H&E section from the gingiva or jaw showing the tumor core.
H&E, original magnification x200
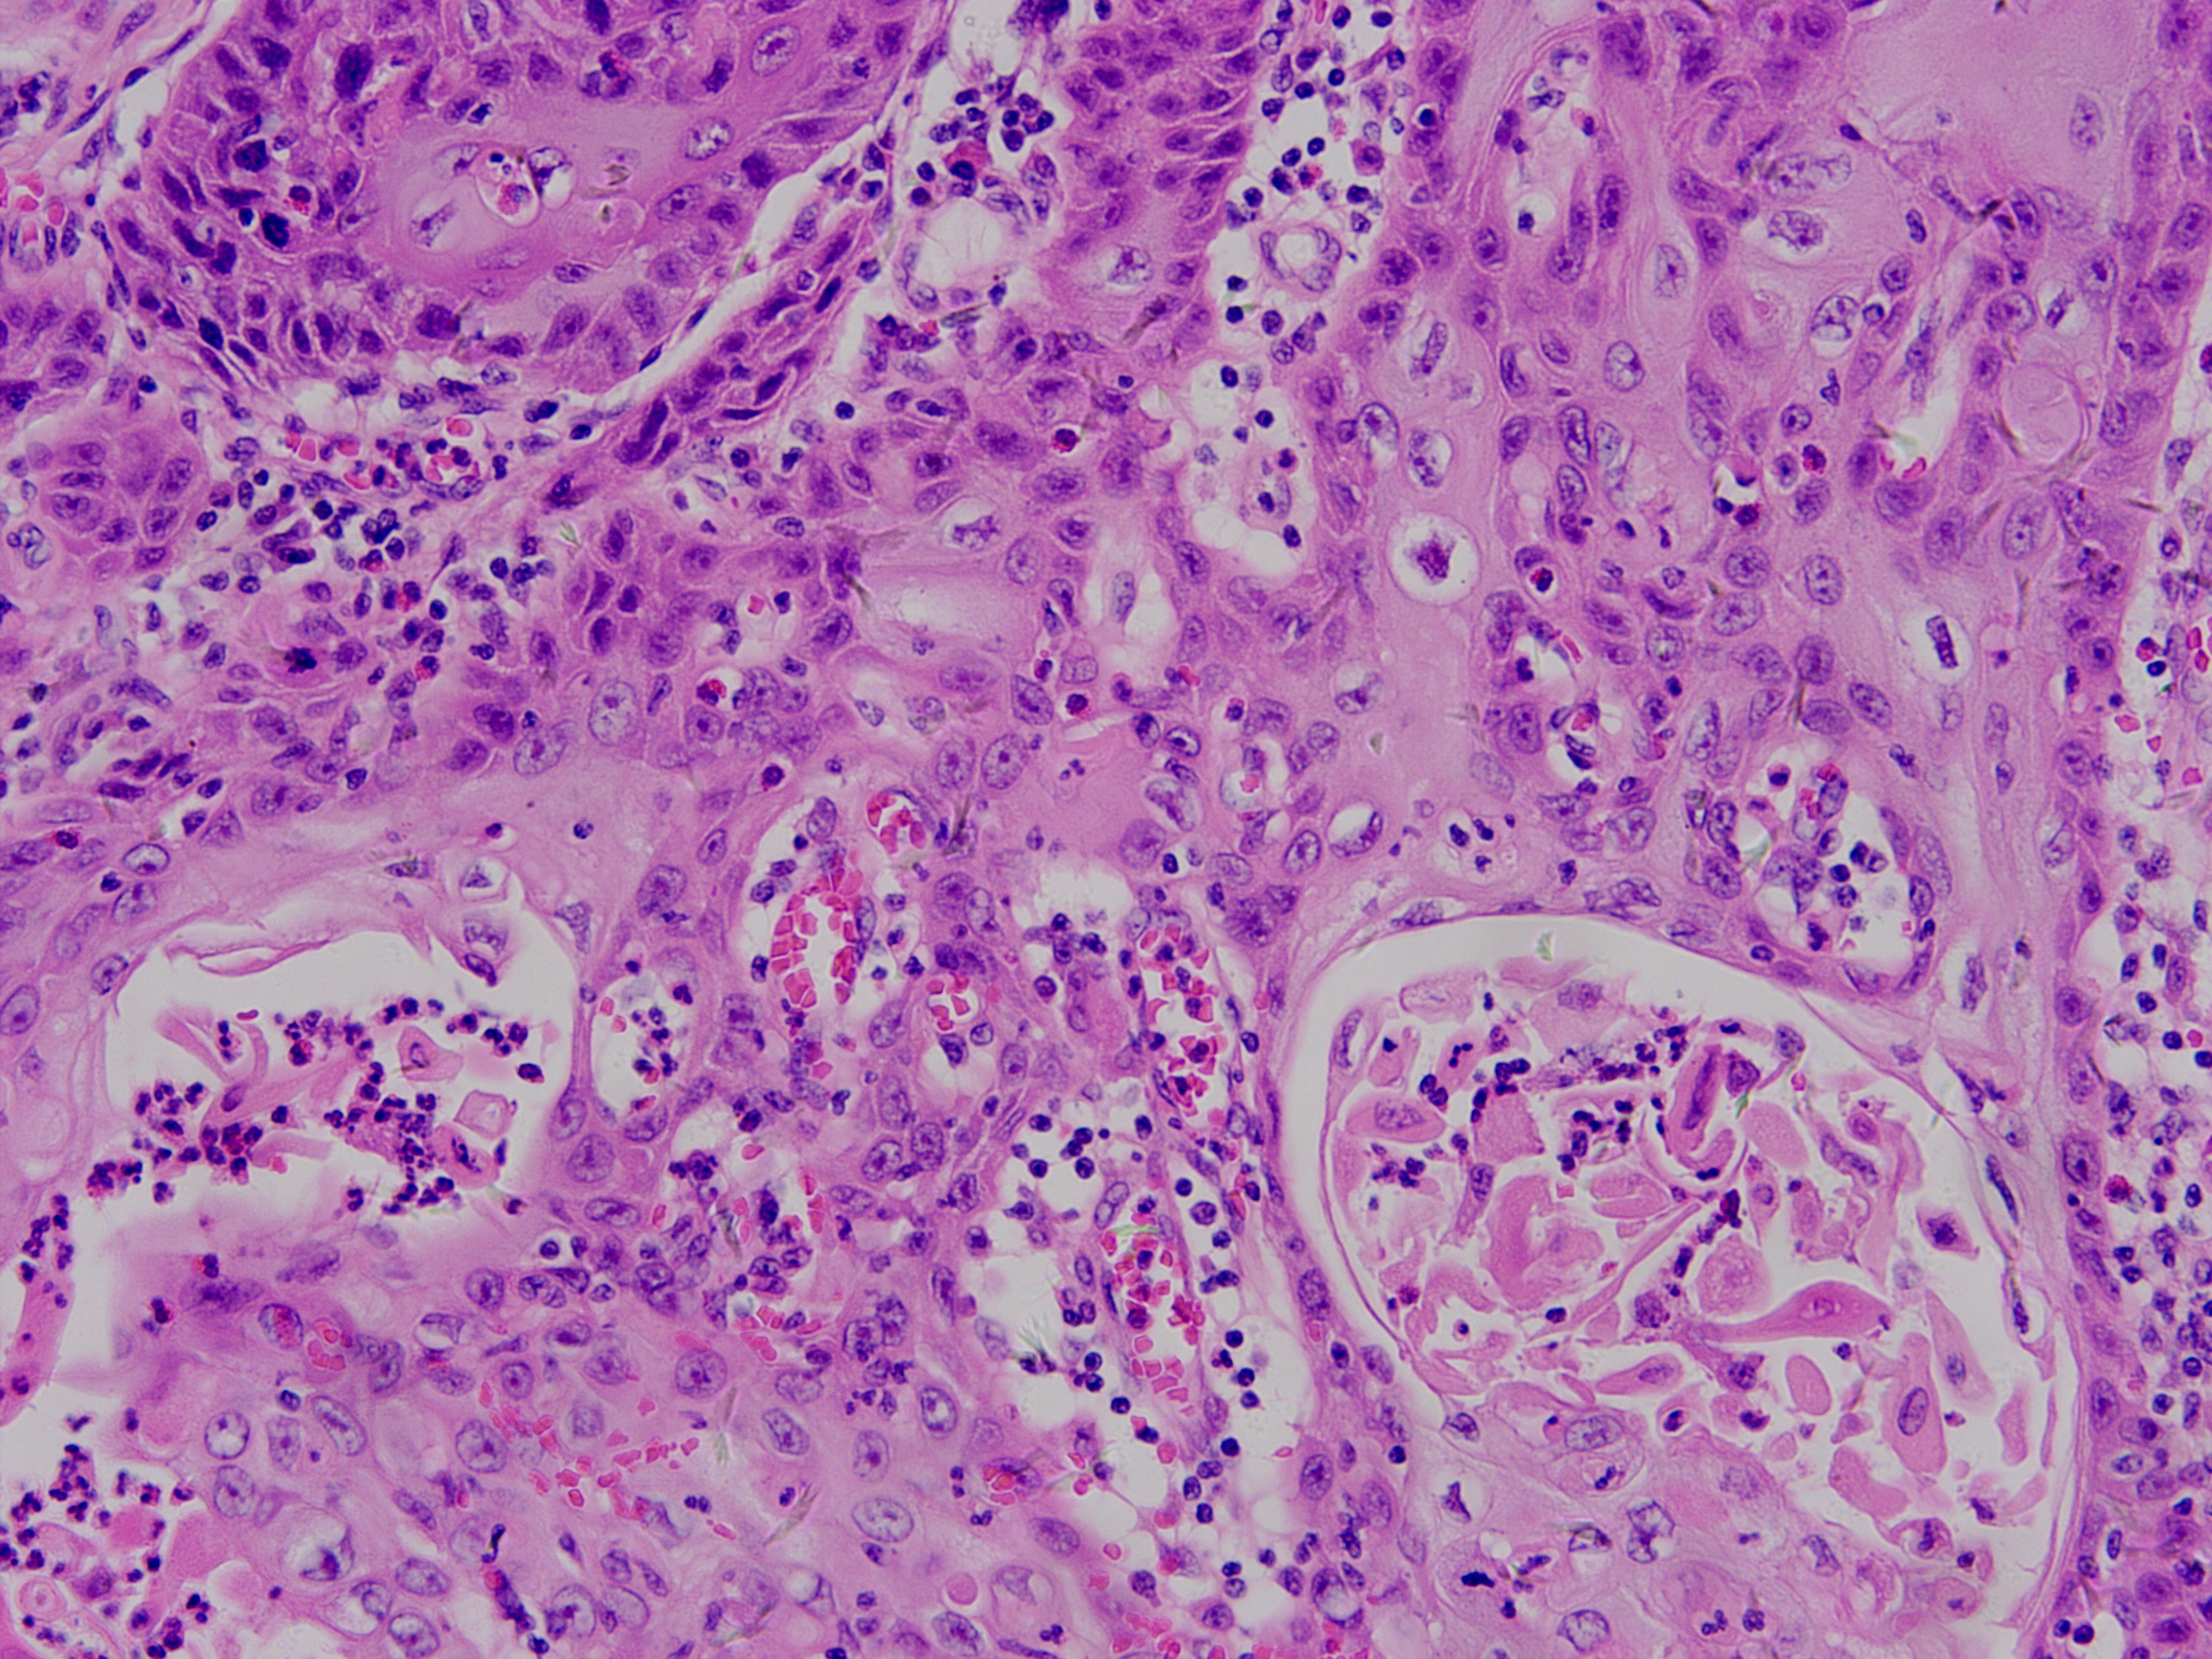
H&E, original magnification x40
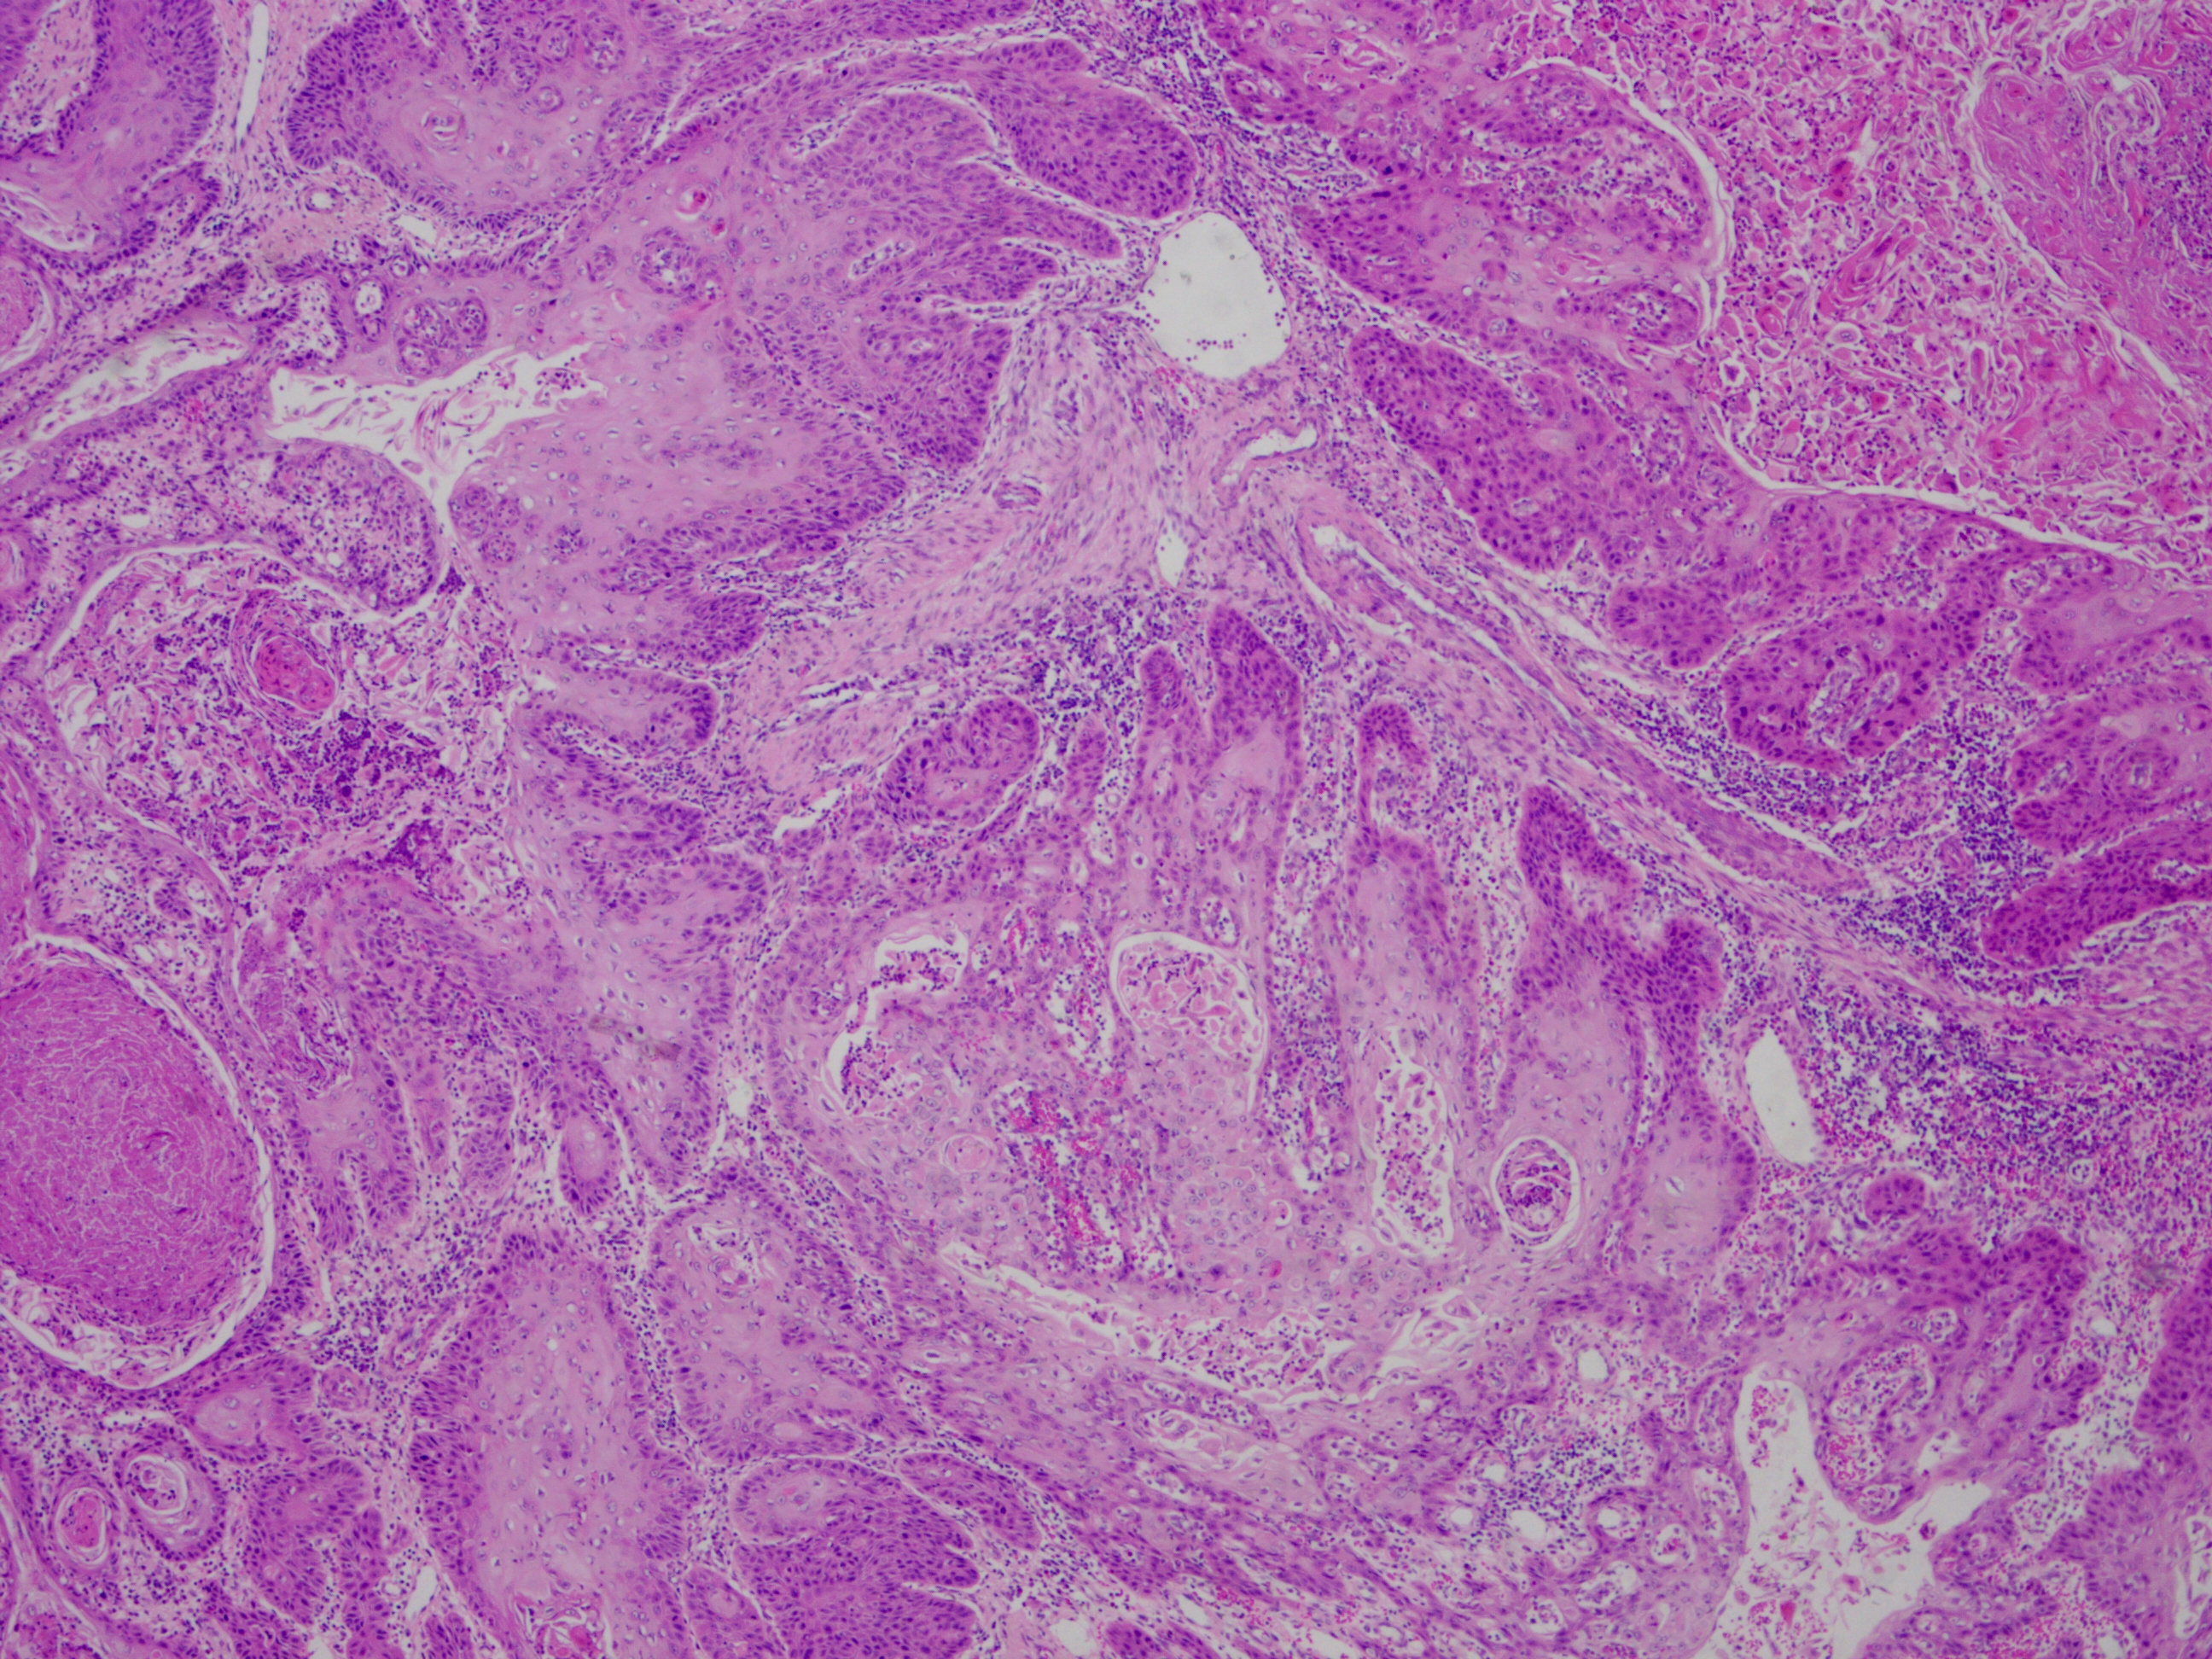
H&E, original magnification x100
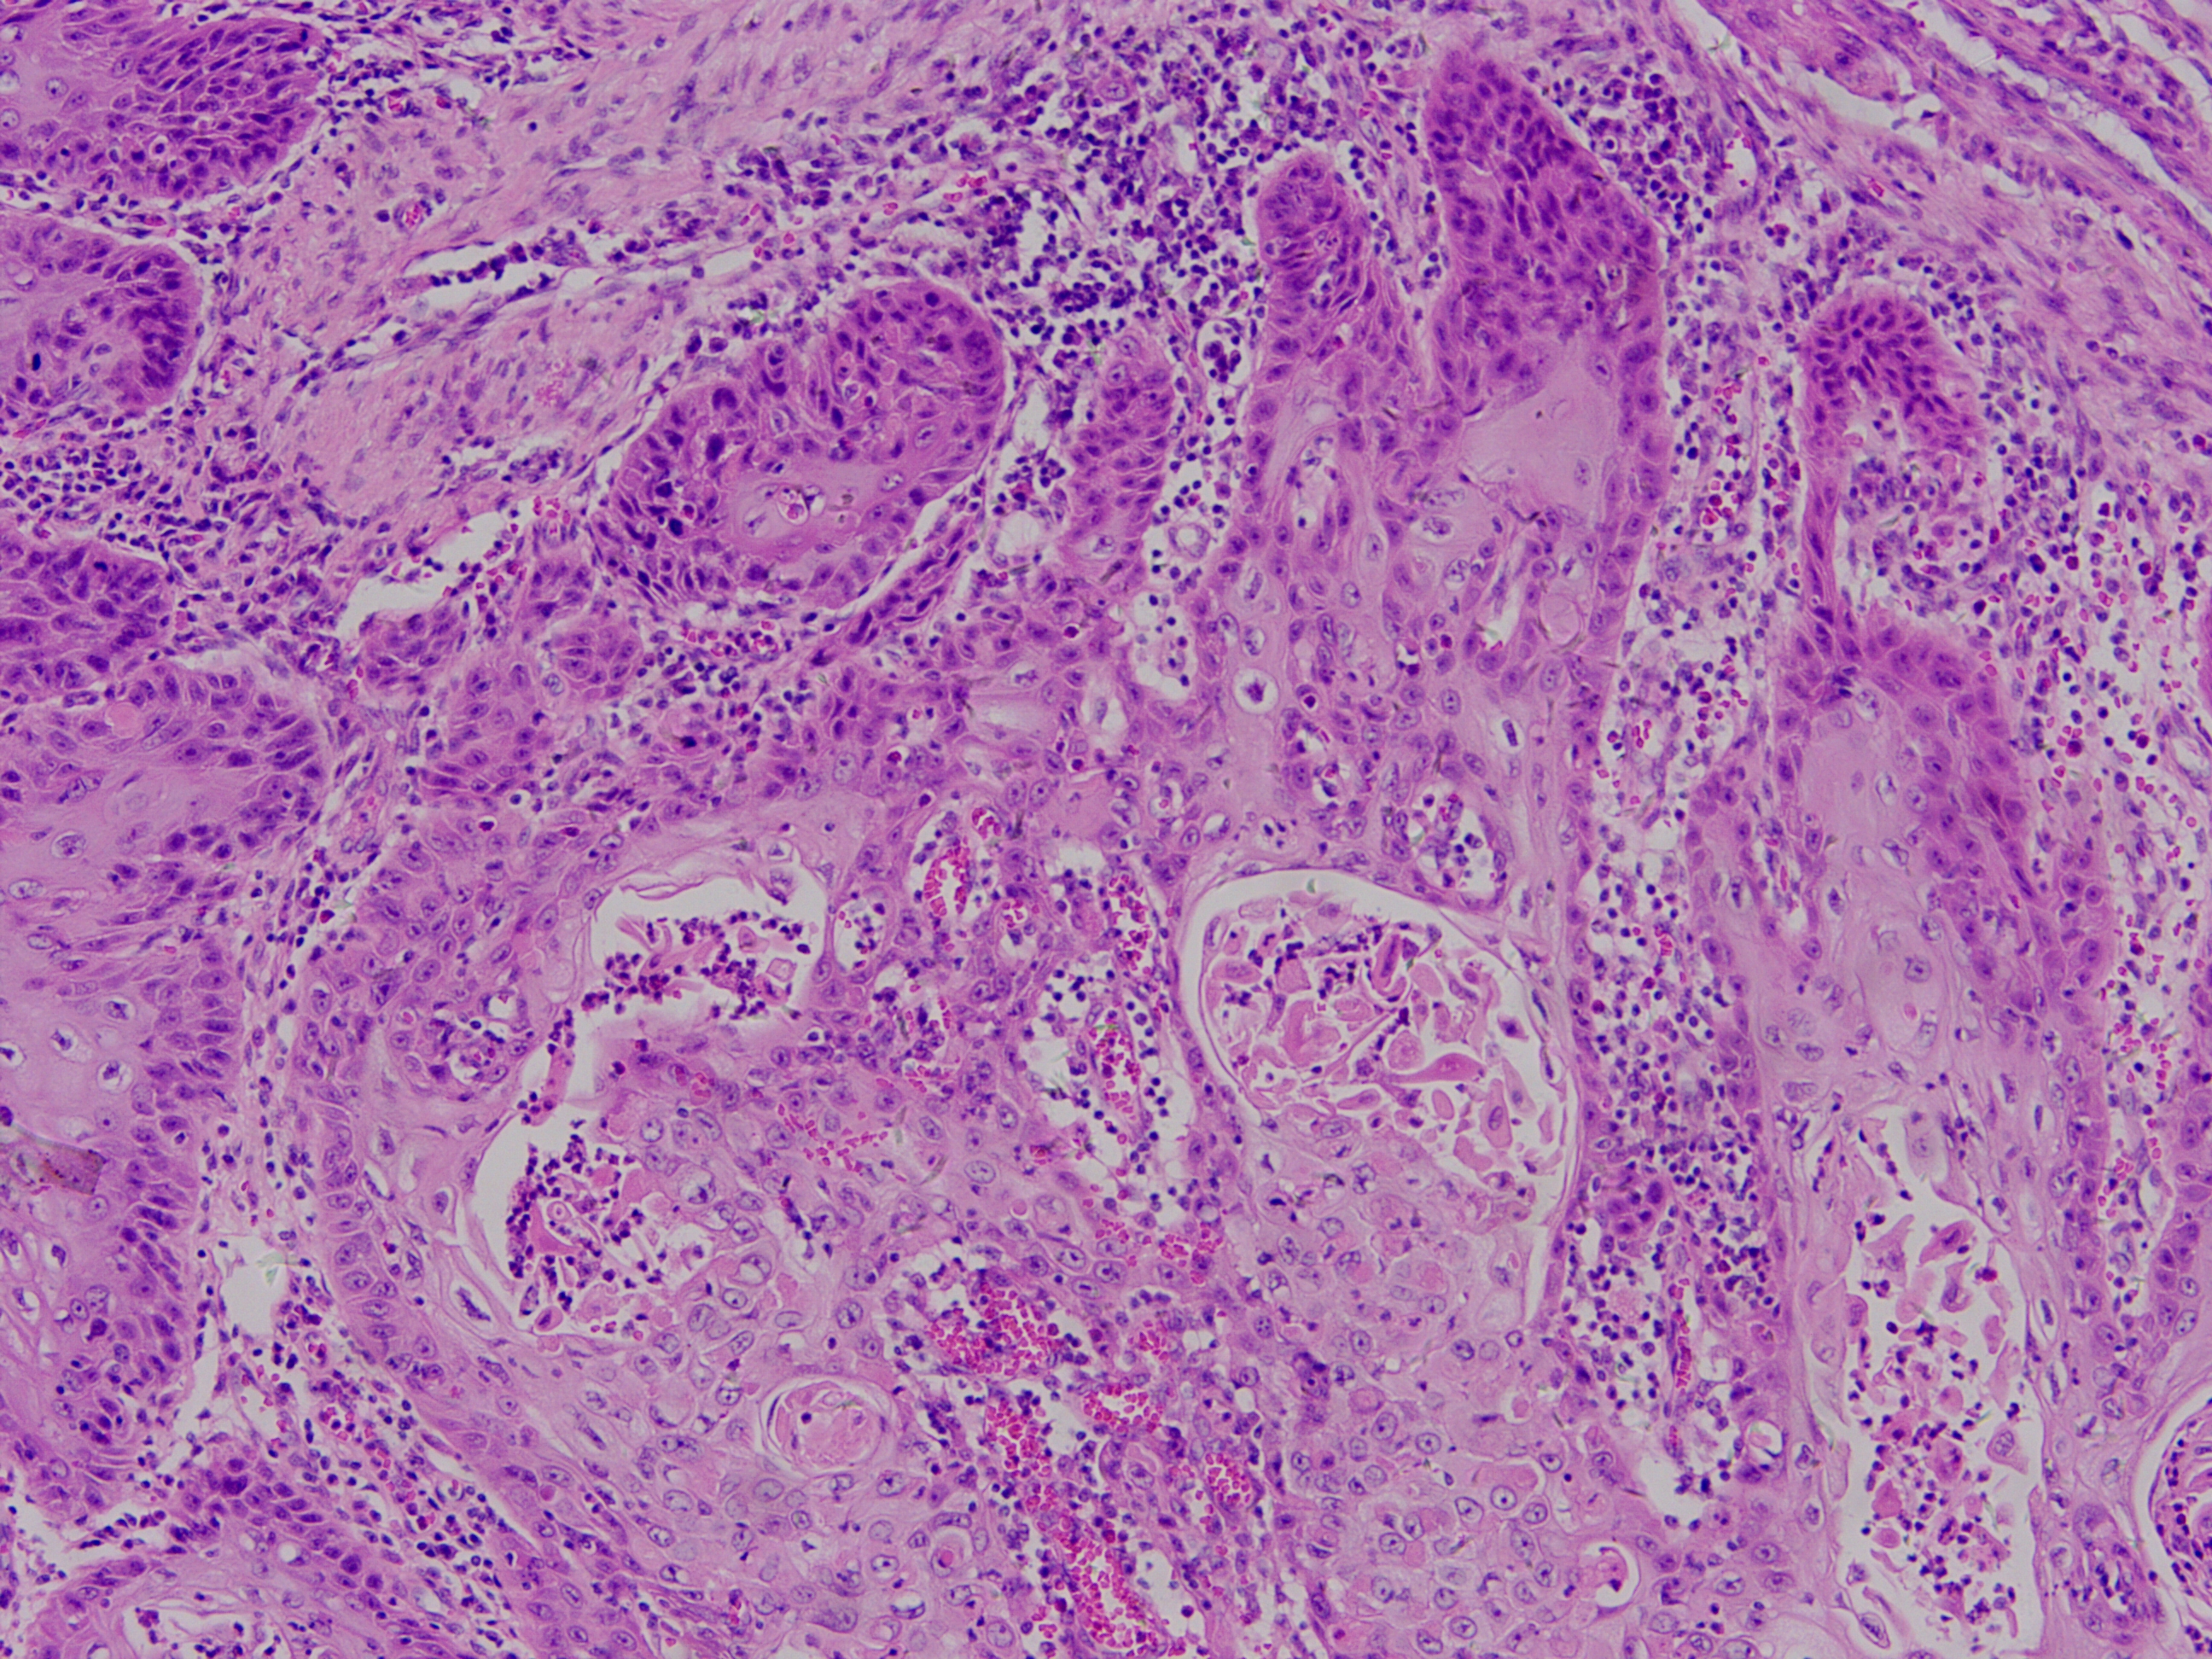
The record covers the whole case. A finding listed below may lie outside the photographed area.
The recorded diagnosis is well differentiated squamous cell carcinoma of the gingiva or jaw. The record does not list vascular invasion, perineural invasion or lymph node metastasis. The resection margin was negative.